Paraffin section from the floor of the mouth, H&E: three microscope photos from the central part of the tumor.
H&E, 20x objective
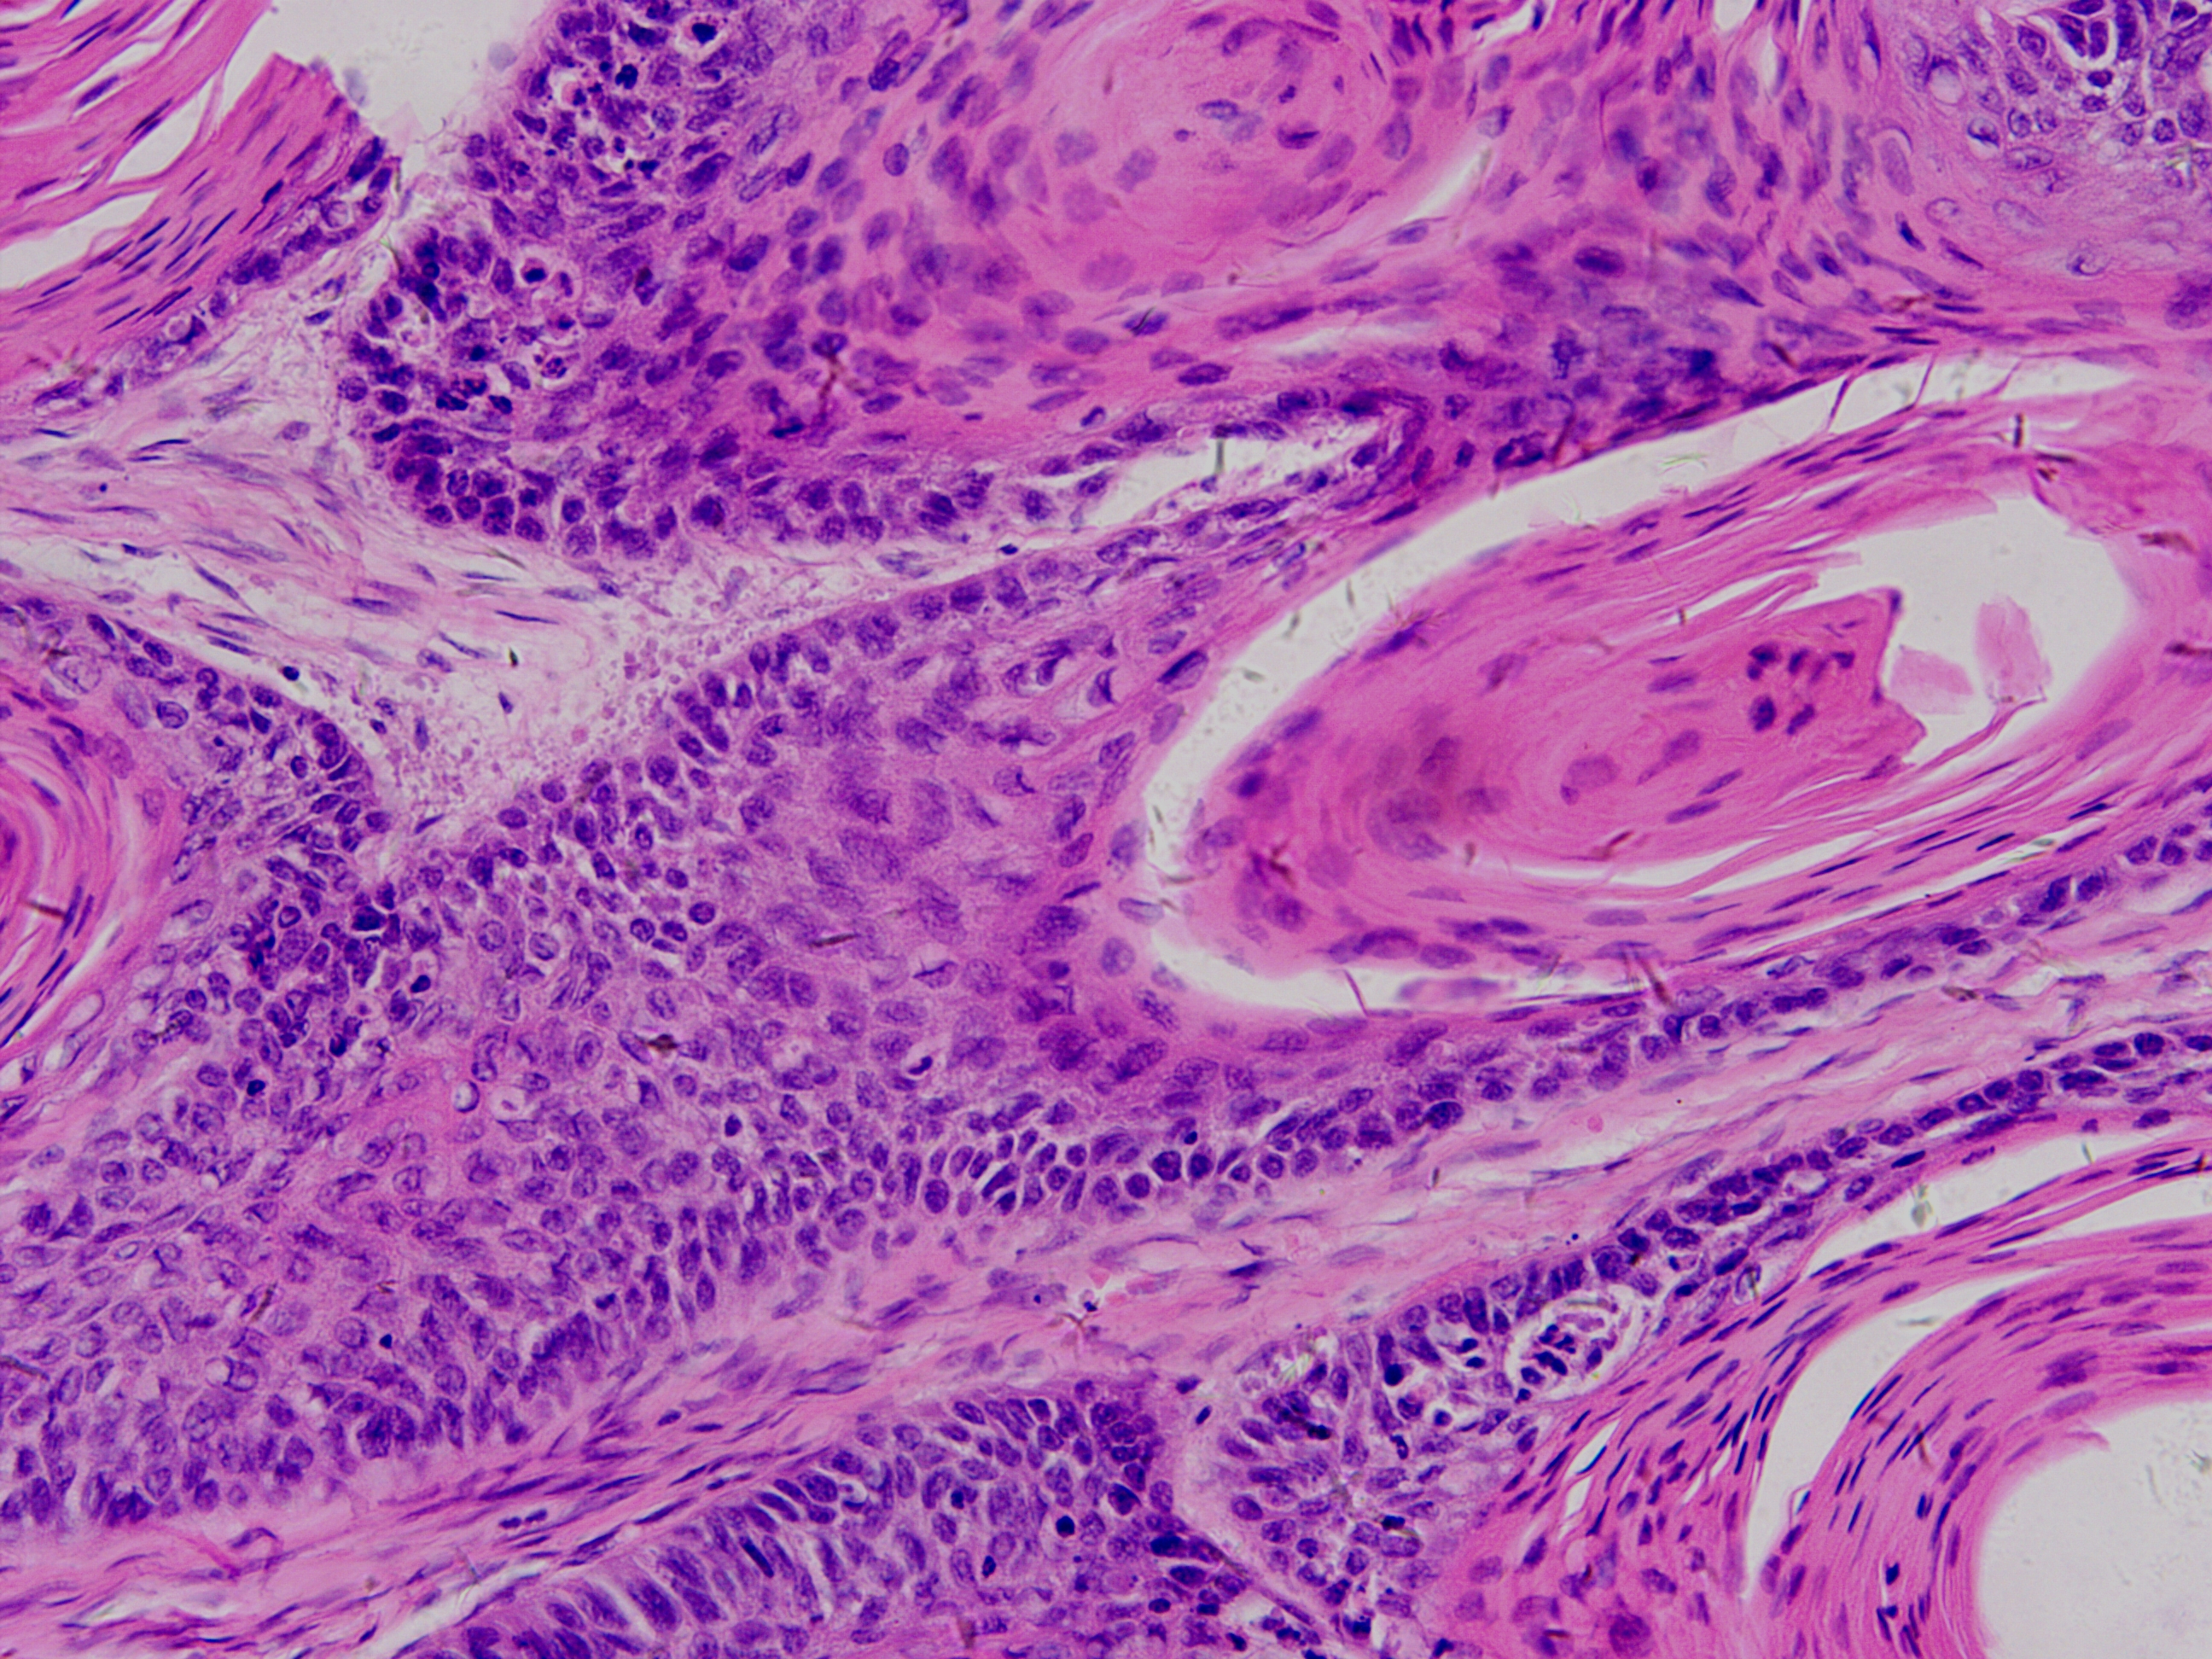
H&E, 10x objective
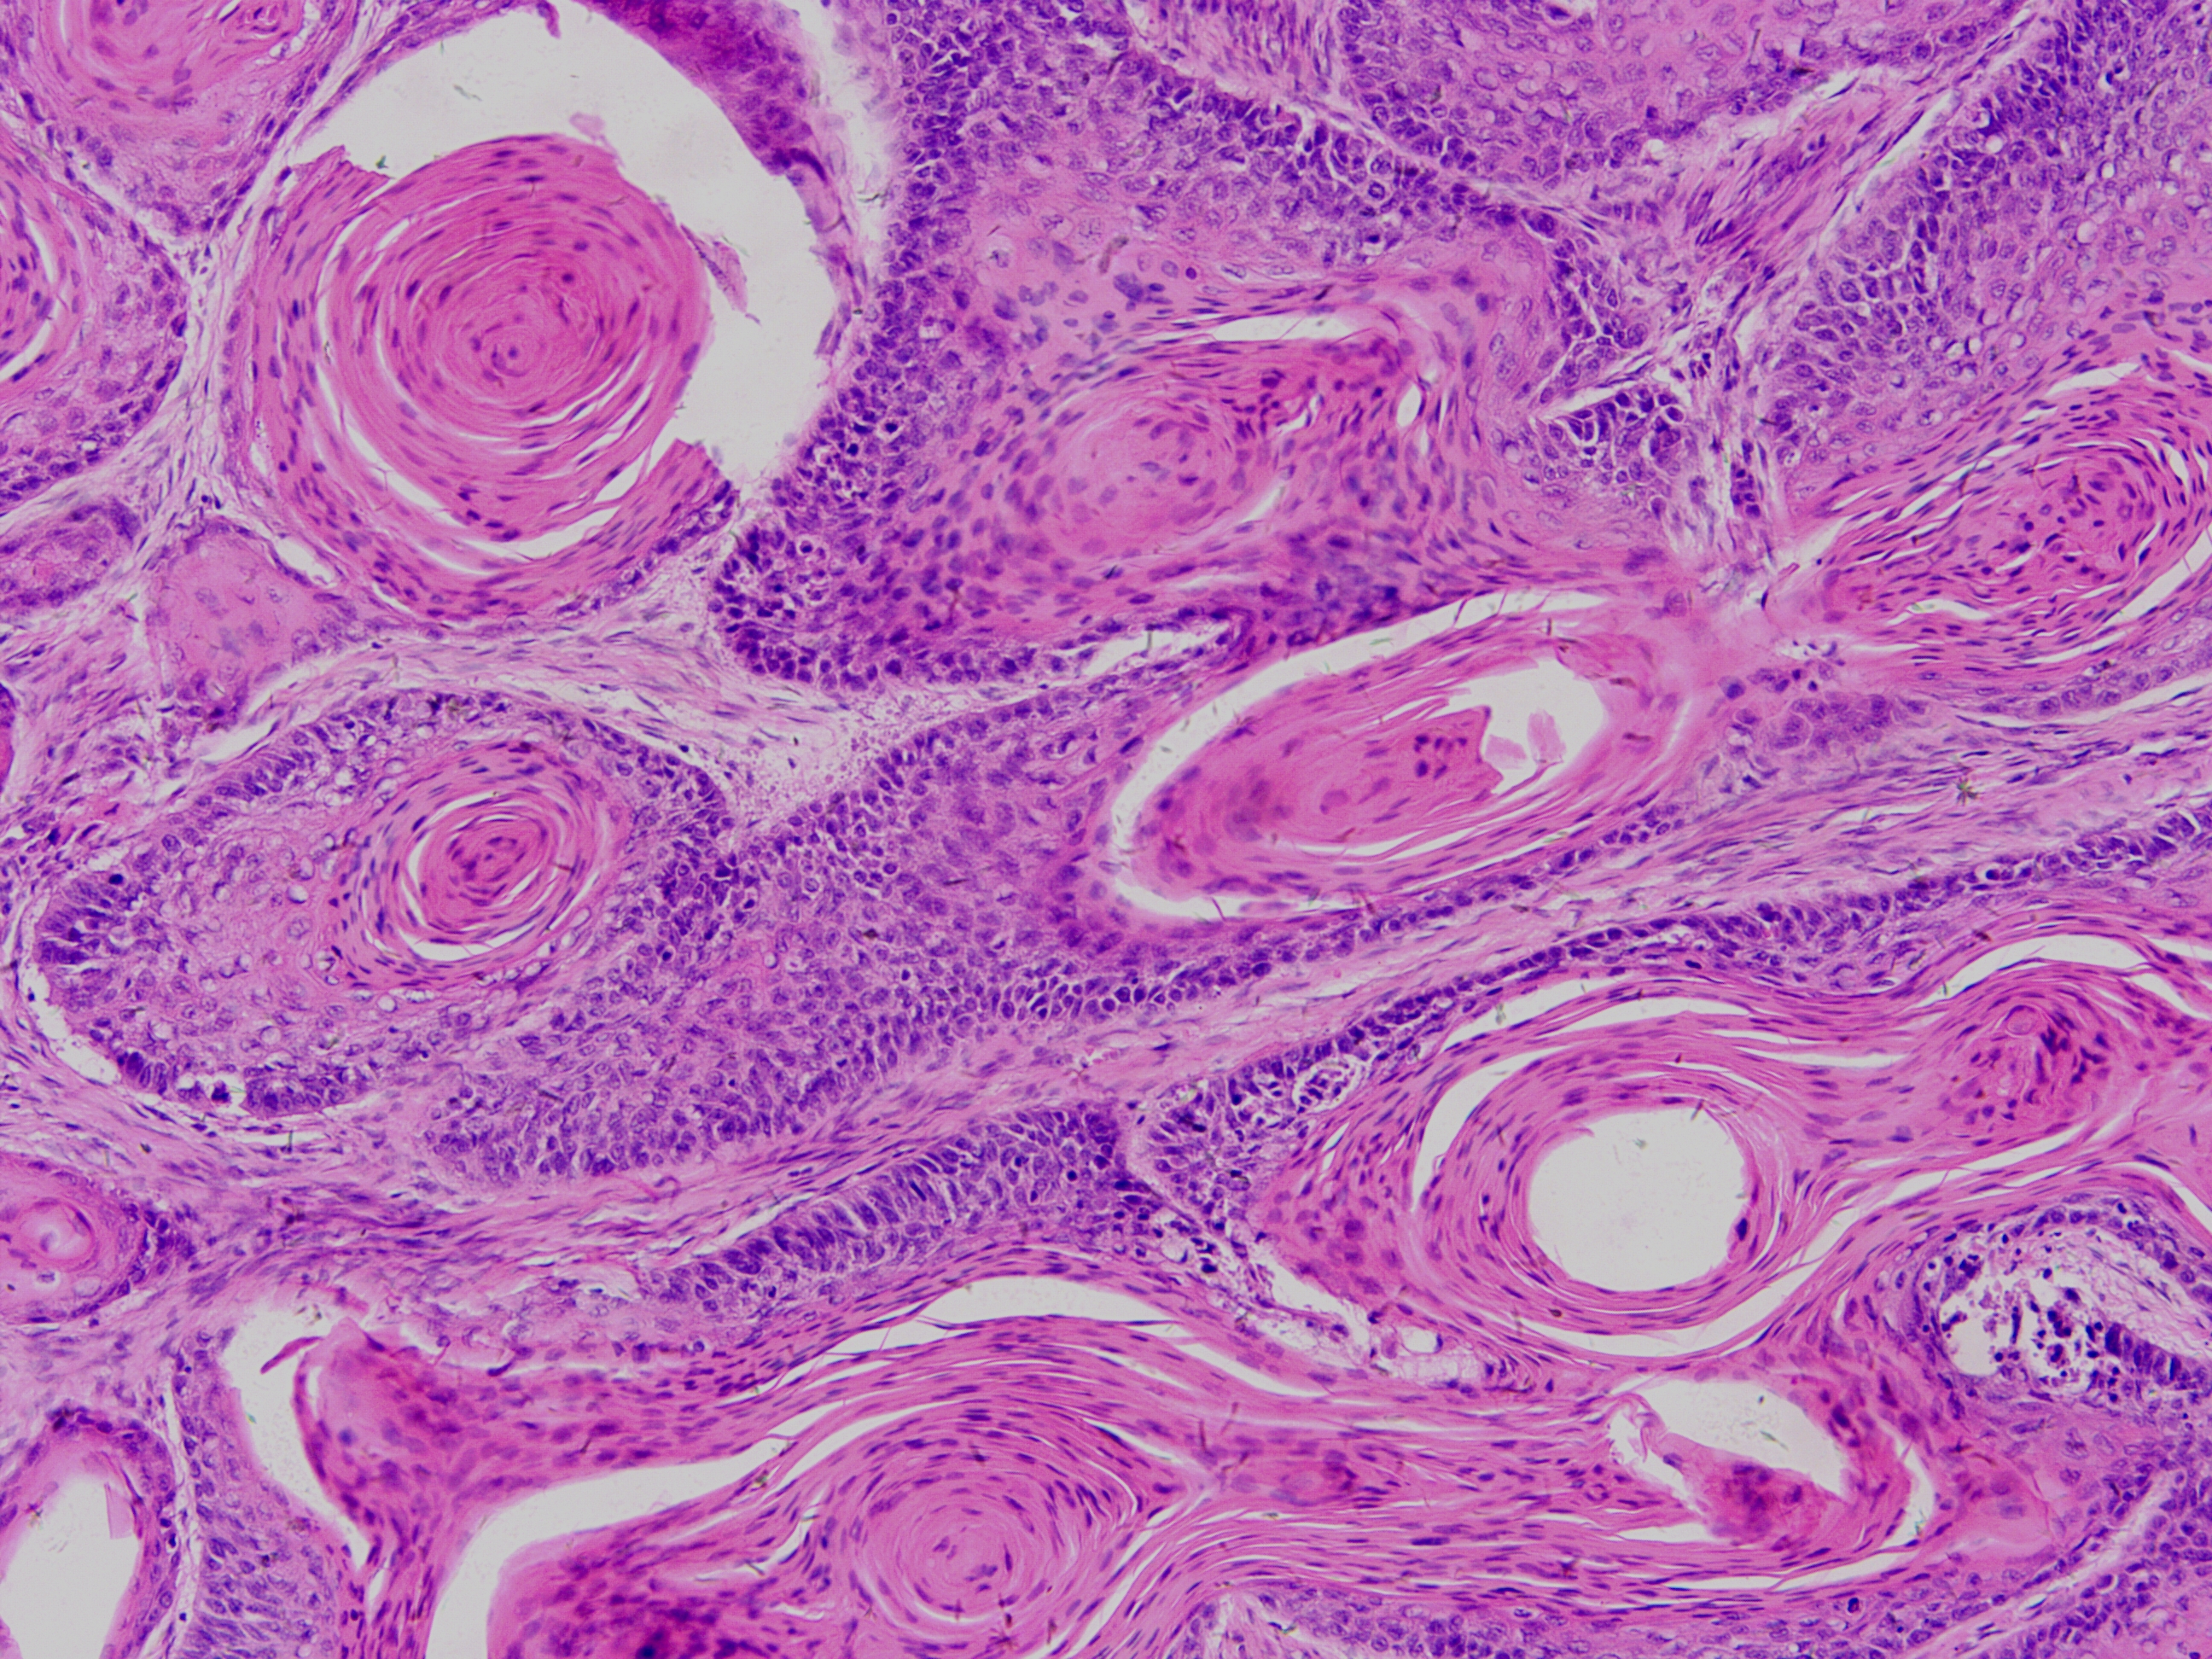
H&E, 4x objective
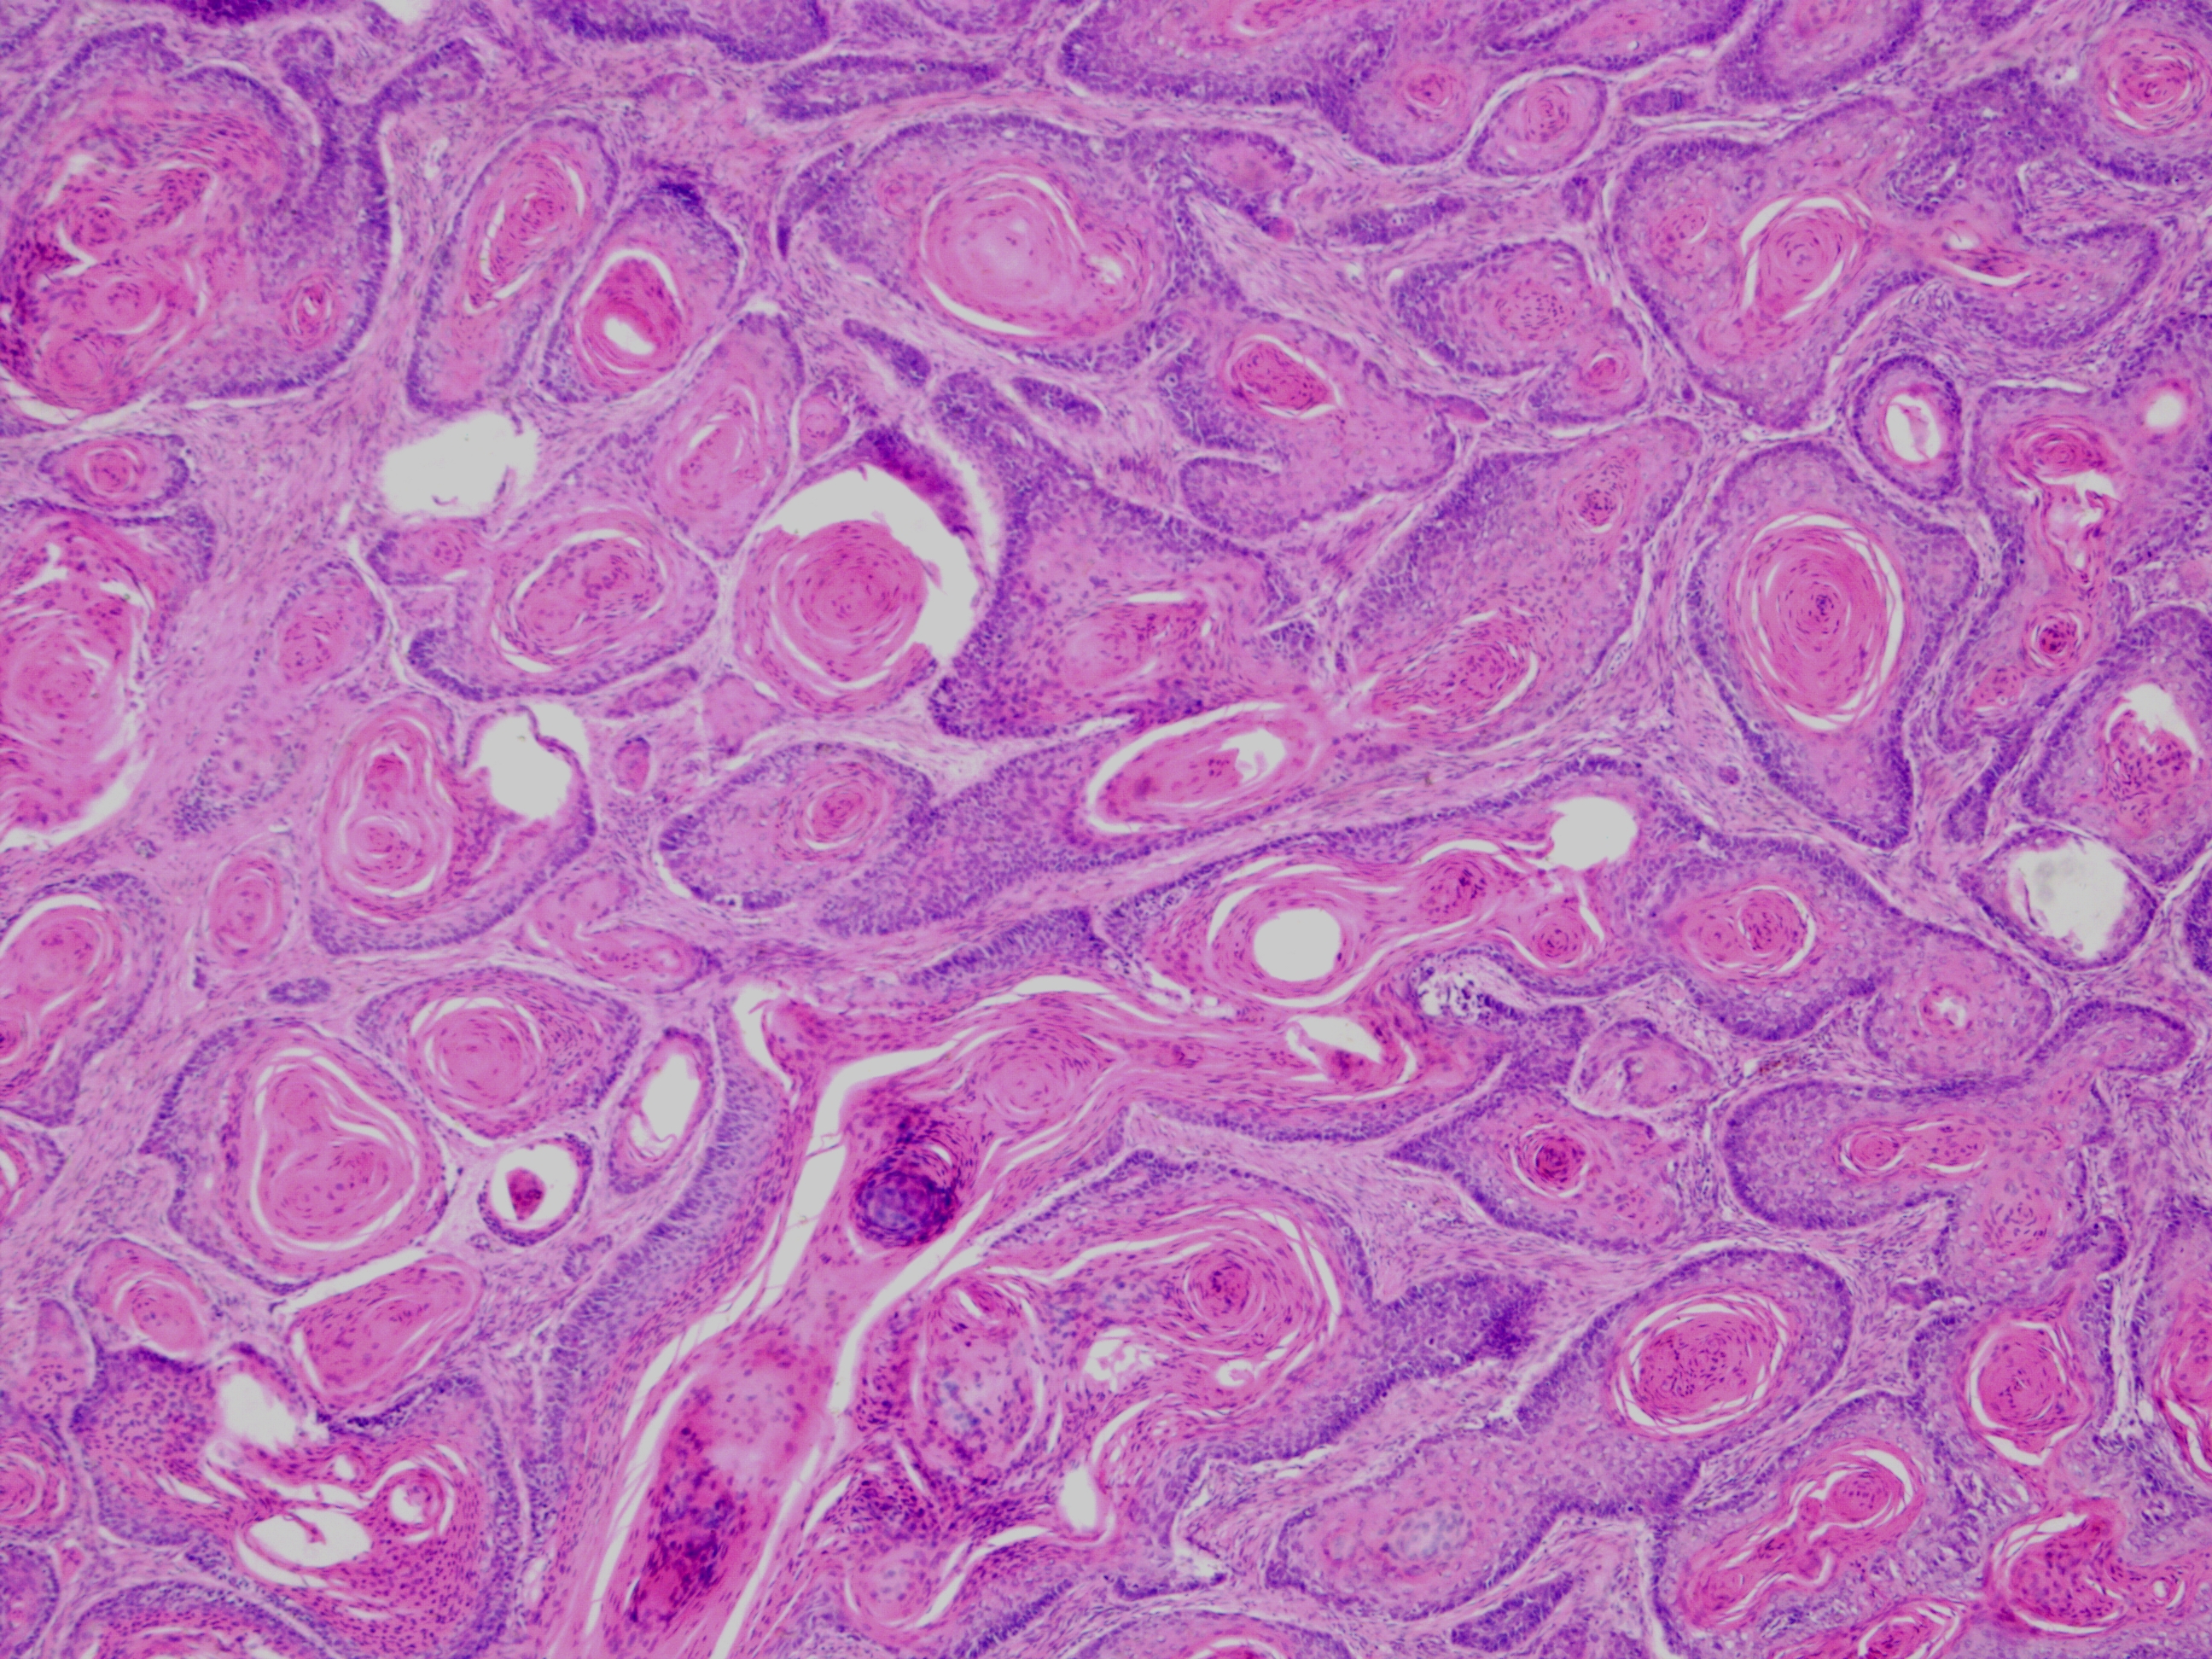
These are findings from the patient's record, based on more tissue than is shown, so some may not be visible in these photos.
Pathology gave a diagnosis of squamous cell carcinoma, moderately differentiated. The record does not list vascular invasion, perineural invasion or lymph node metastasis. The resection margin was recorded as negative.